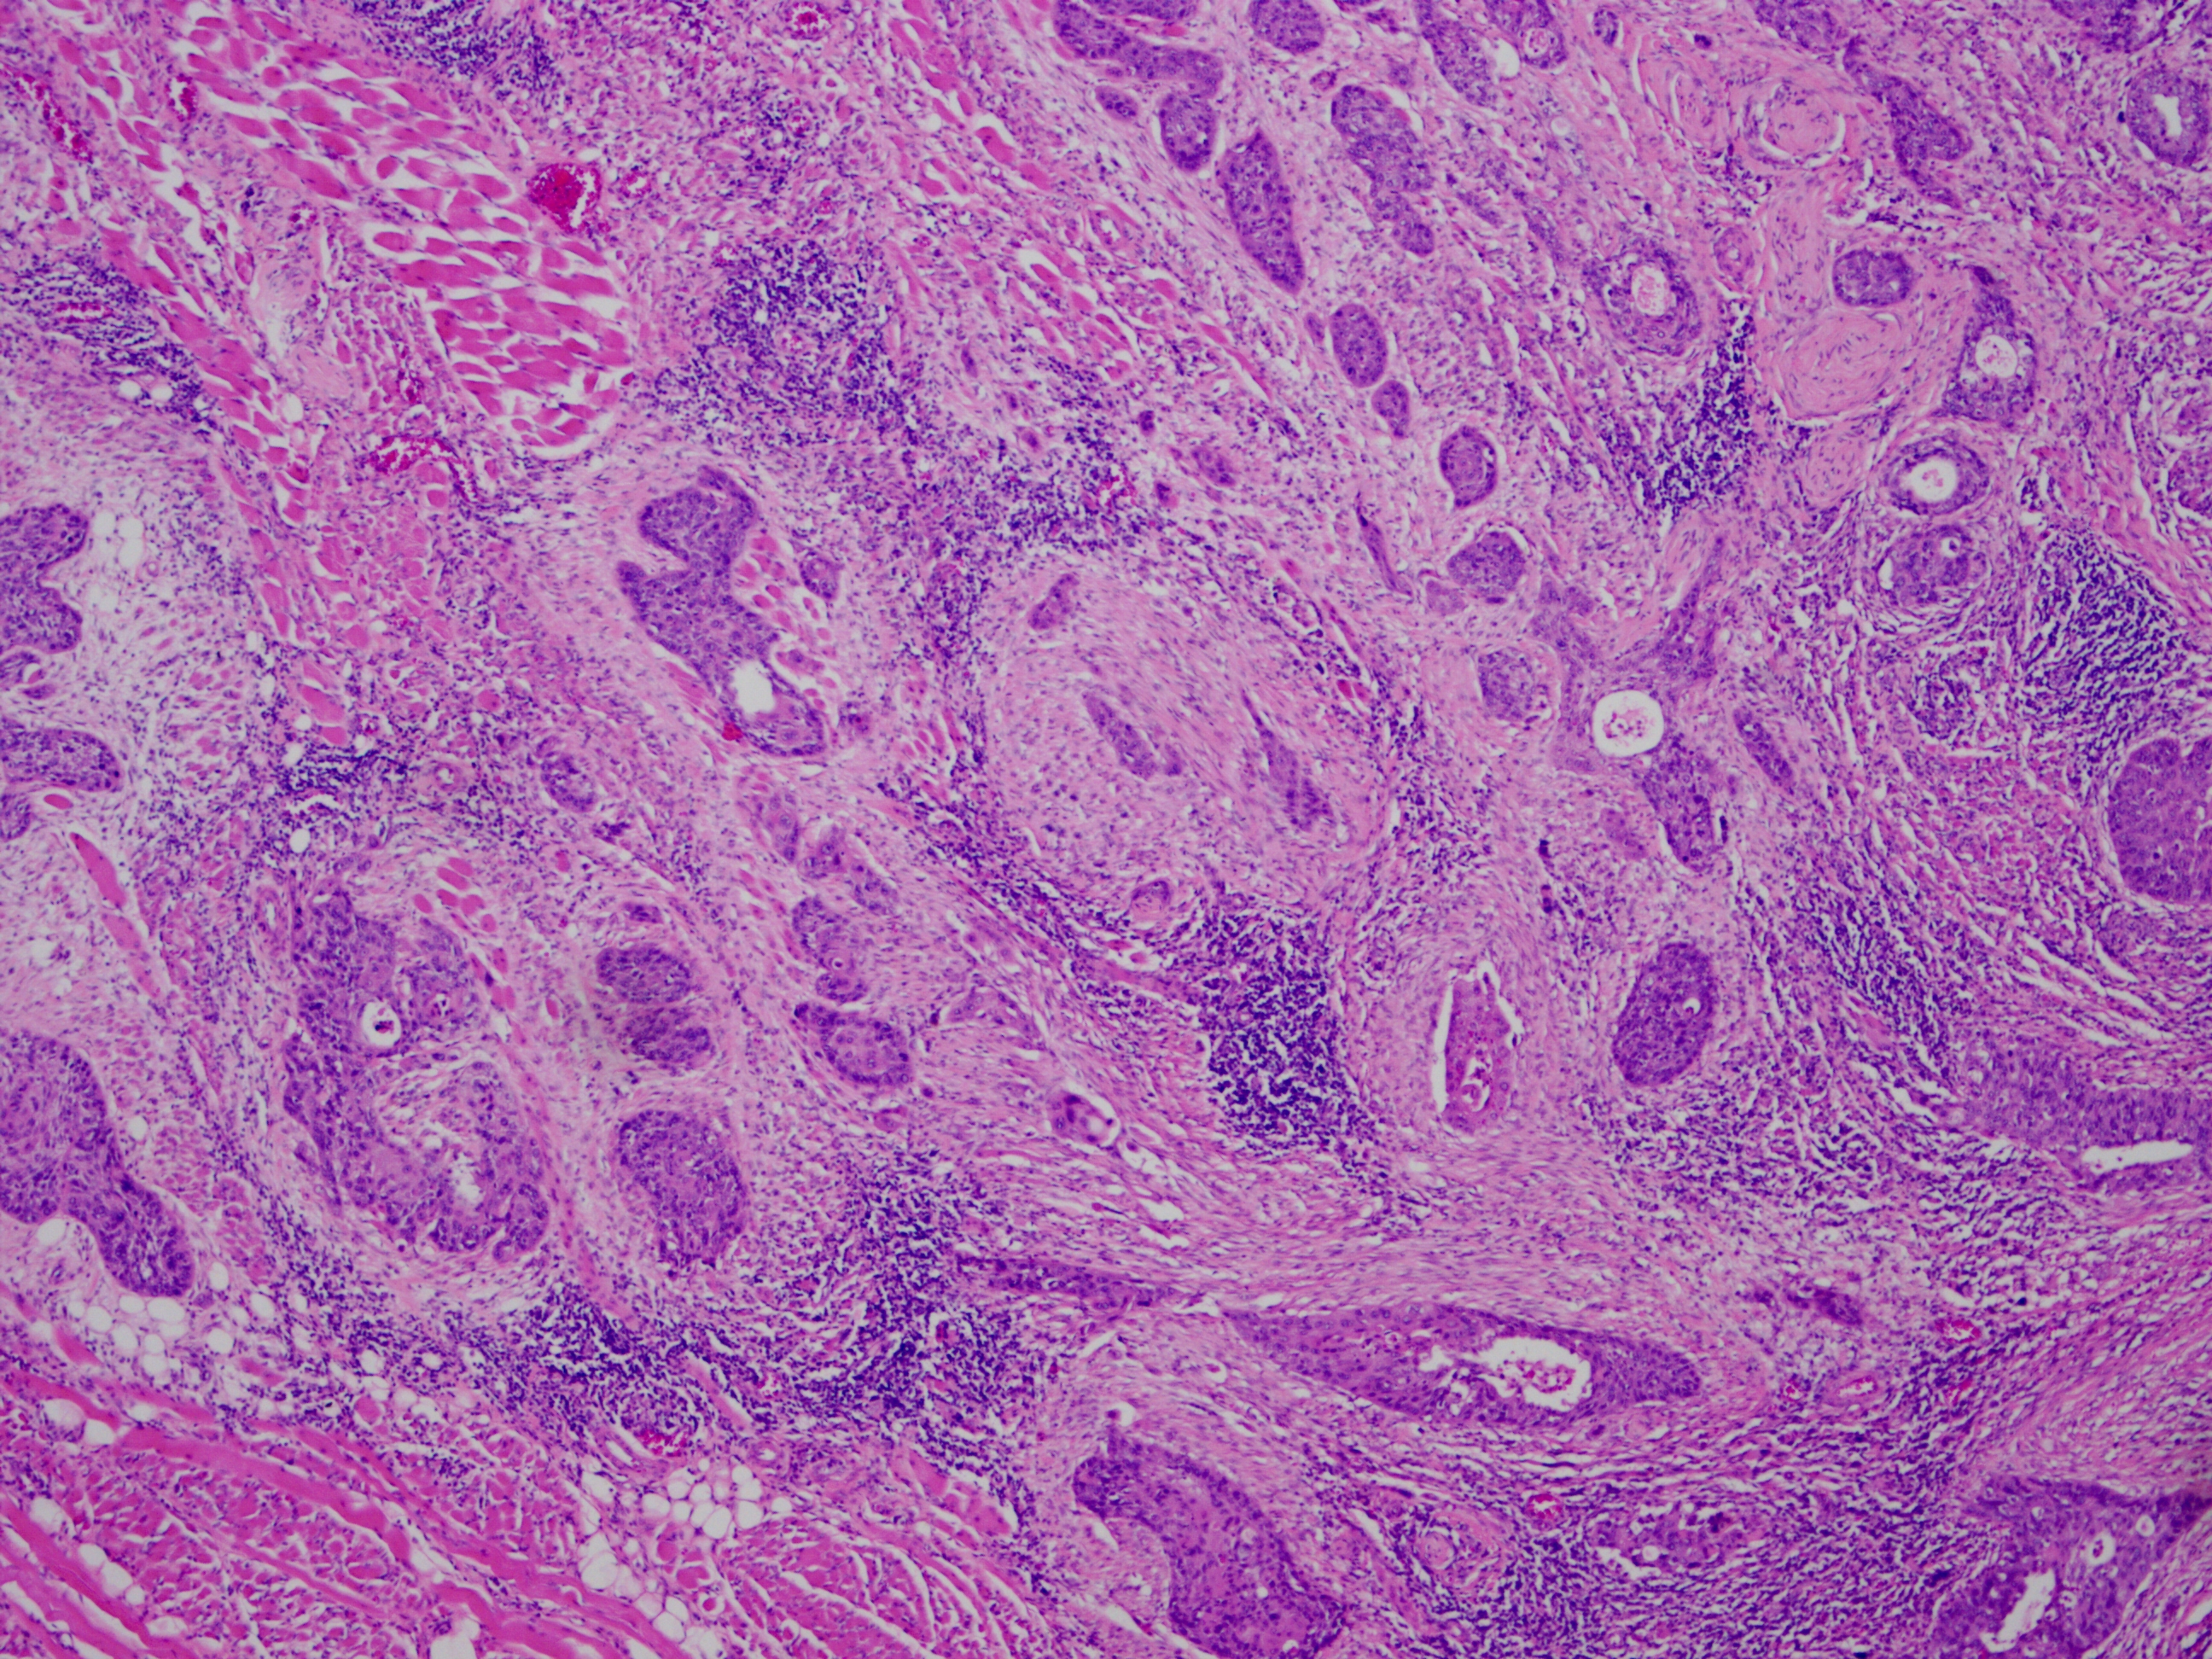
(H&E, 4x objective)
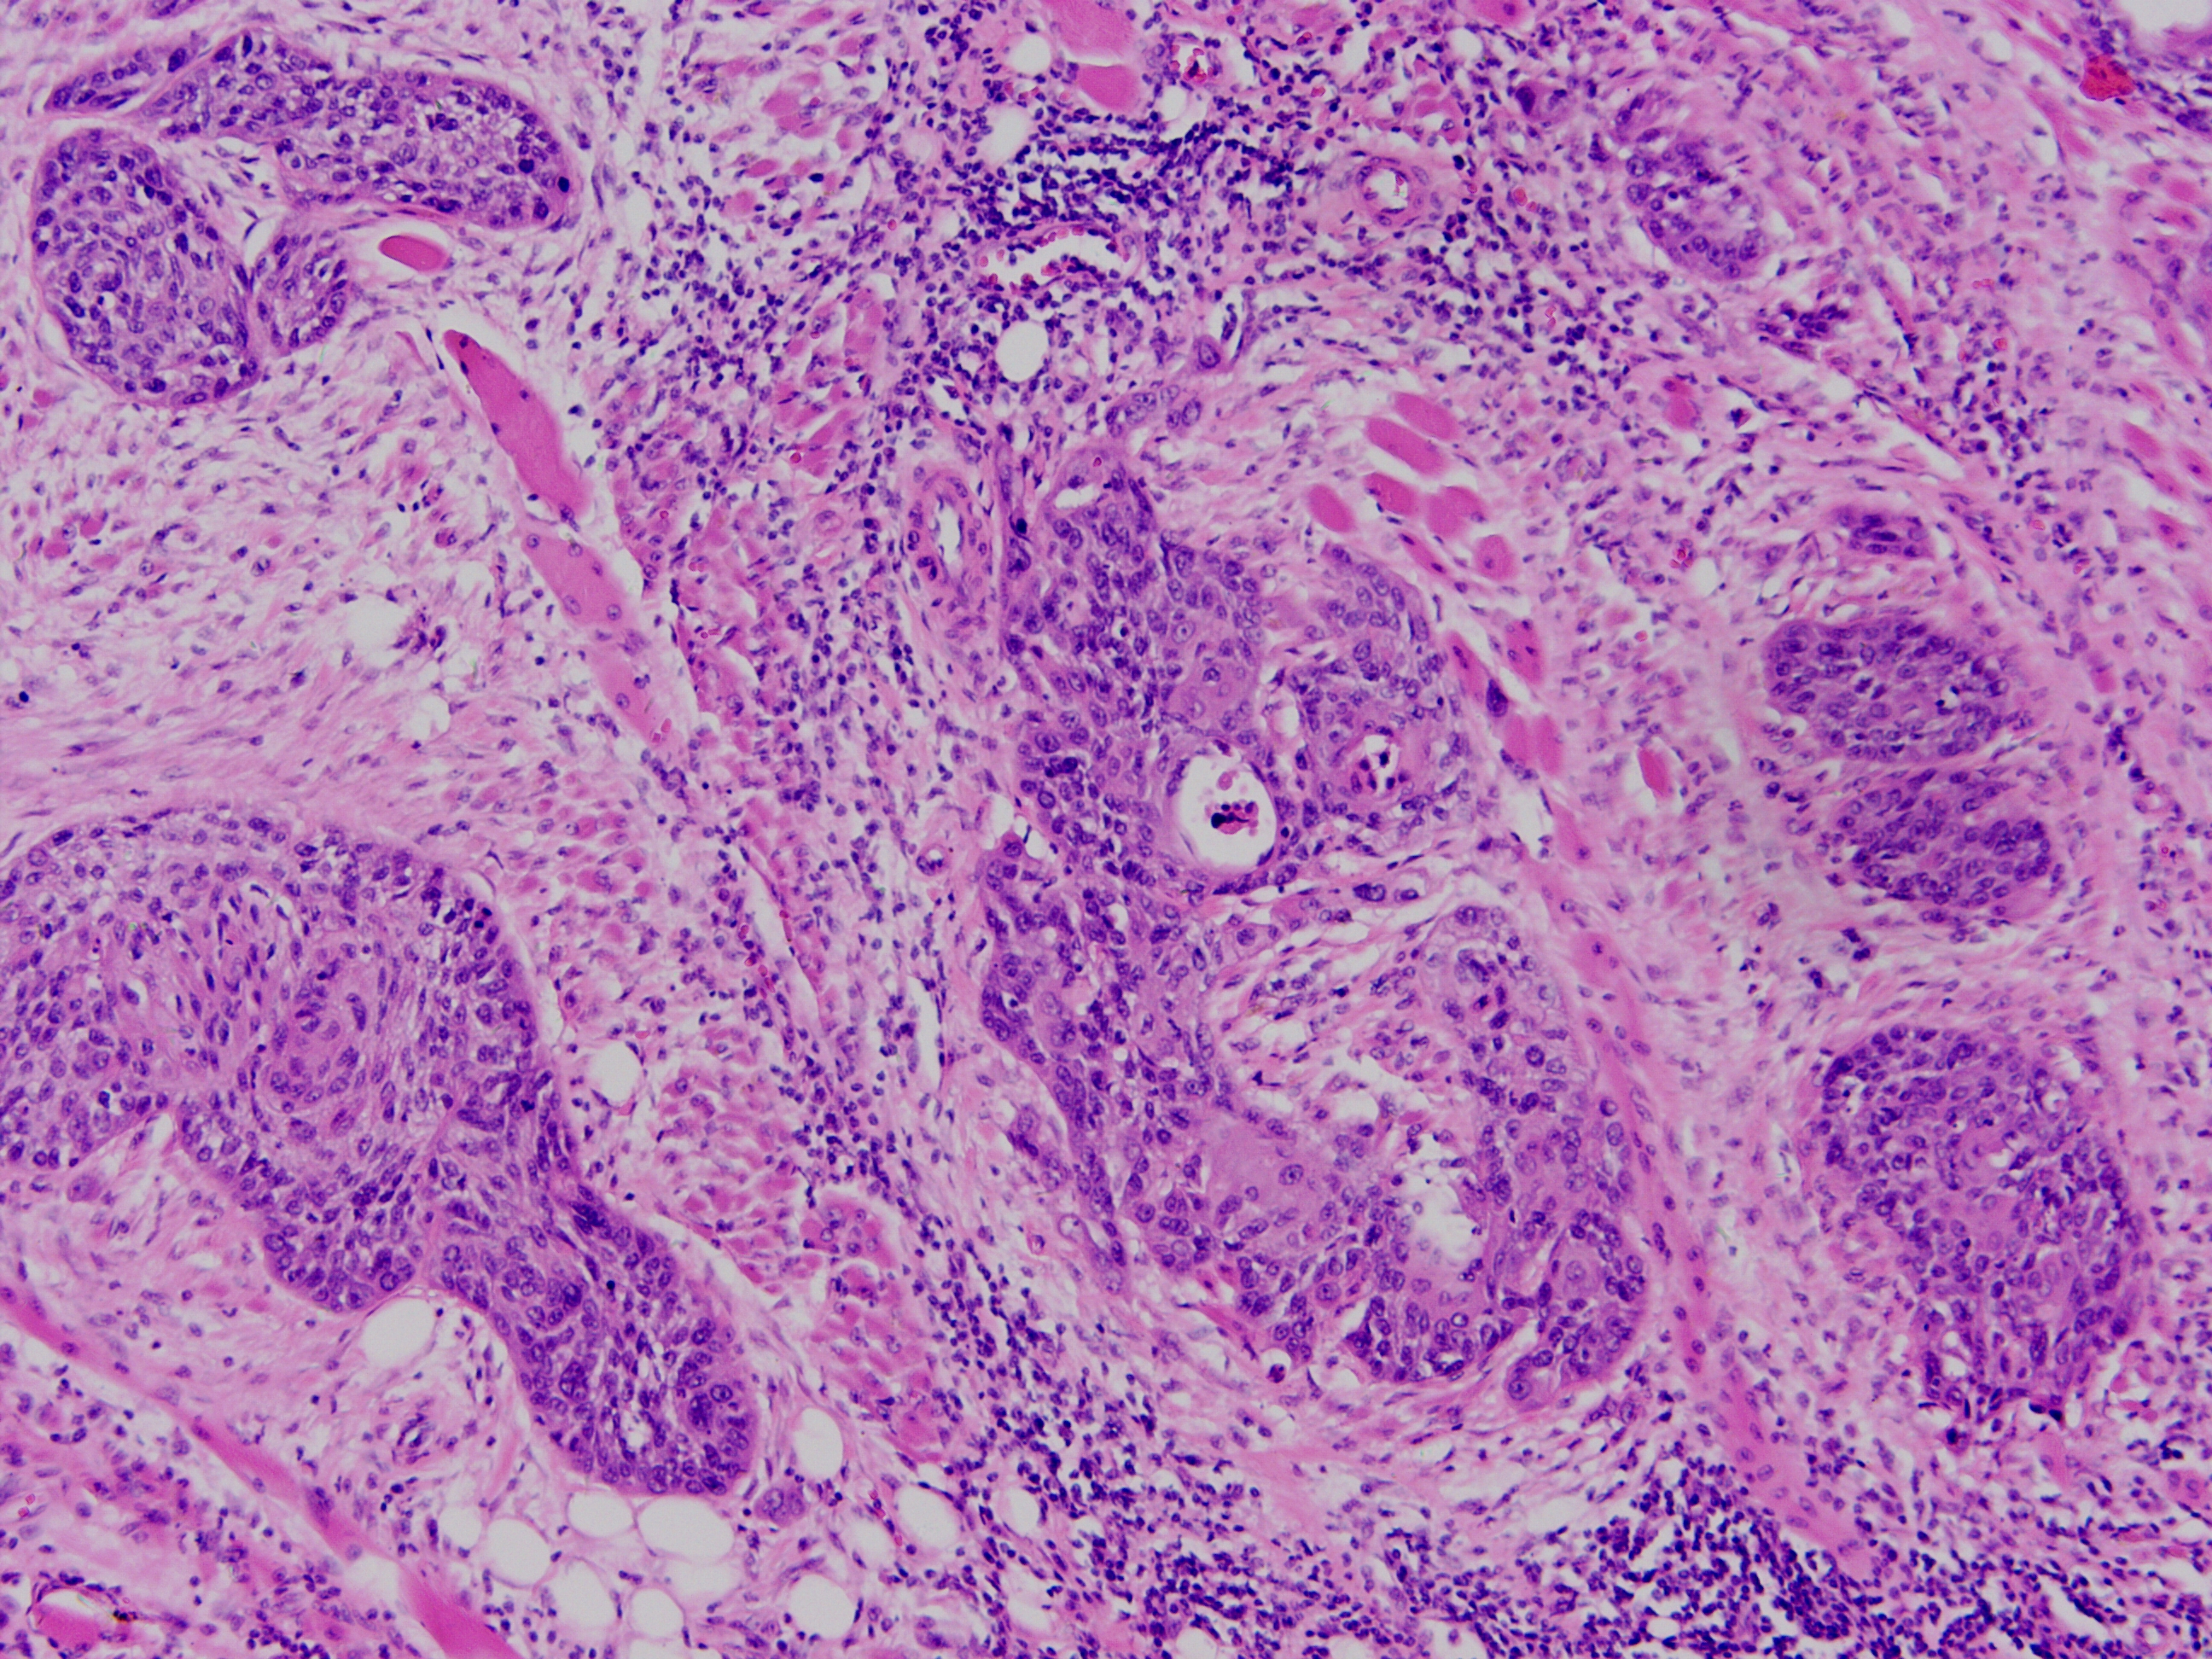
(H&E, 10x objective)
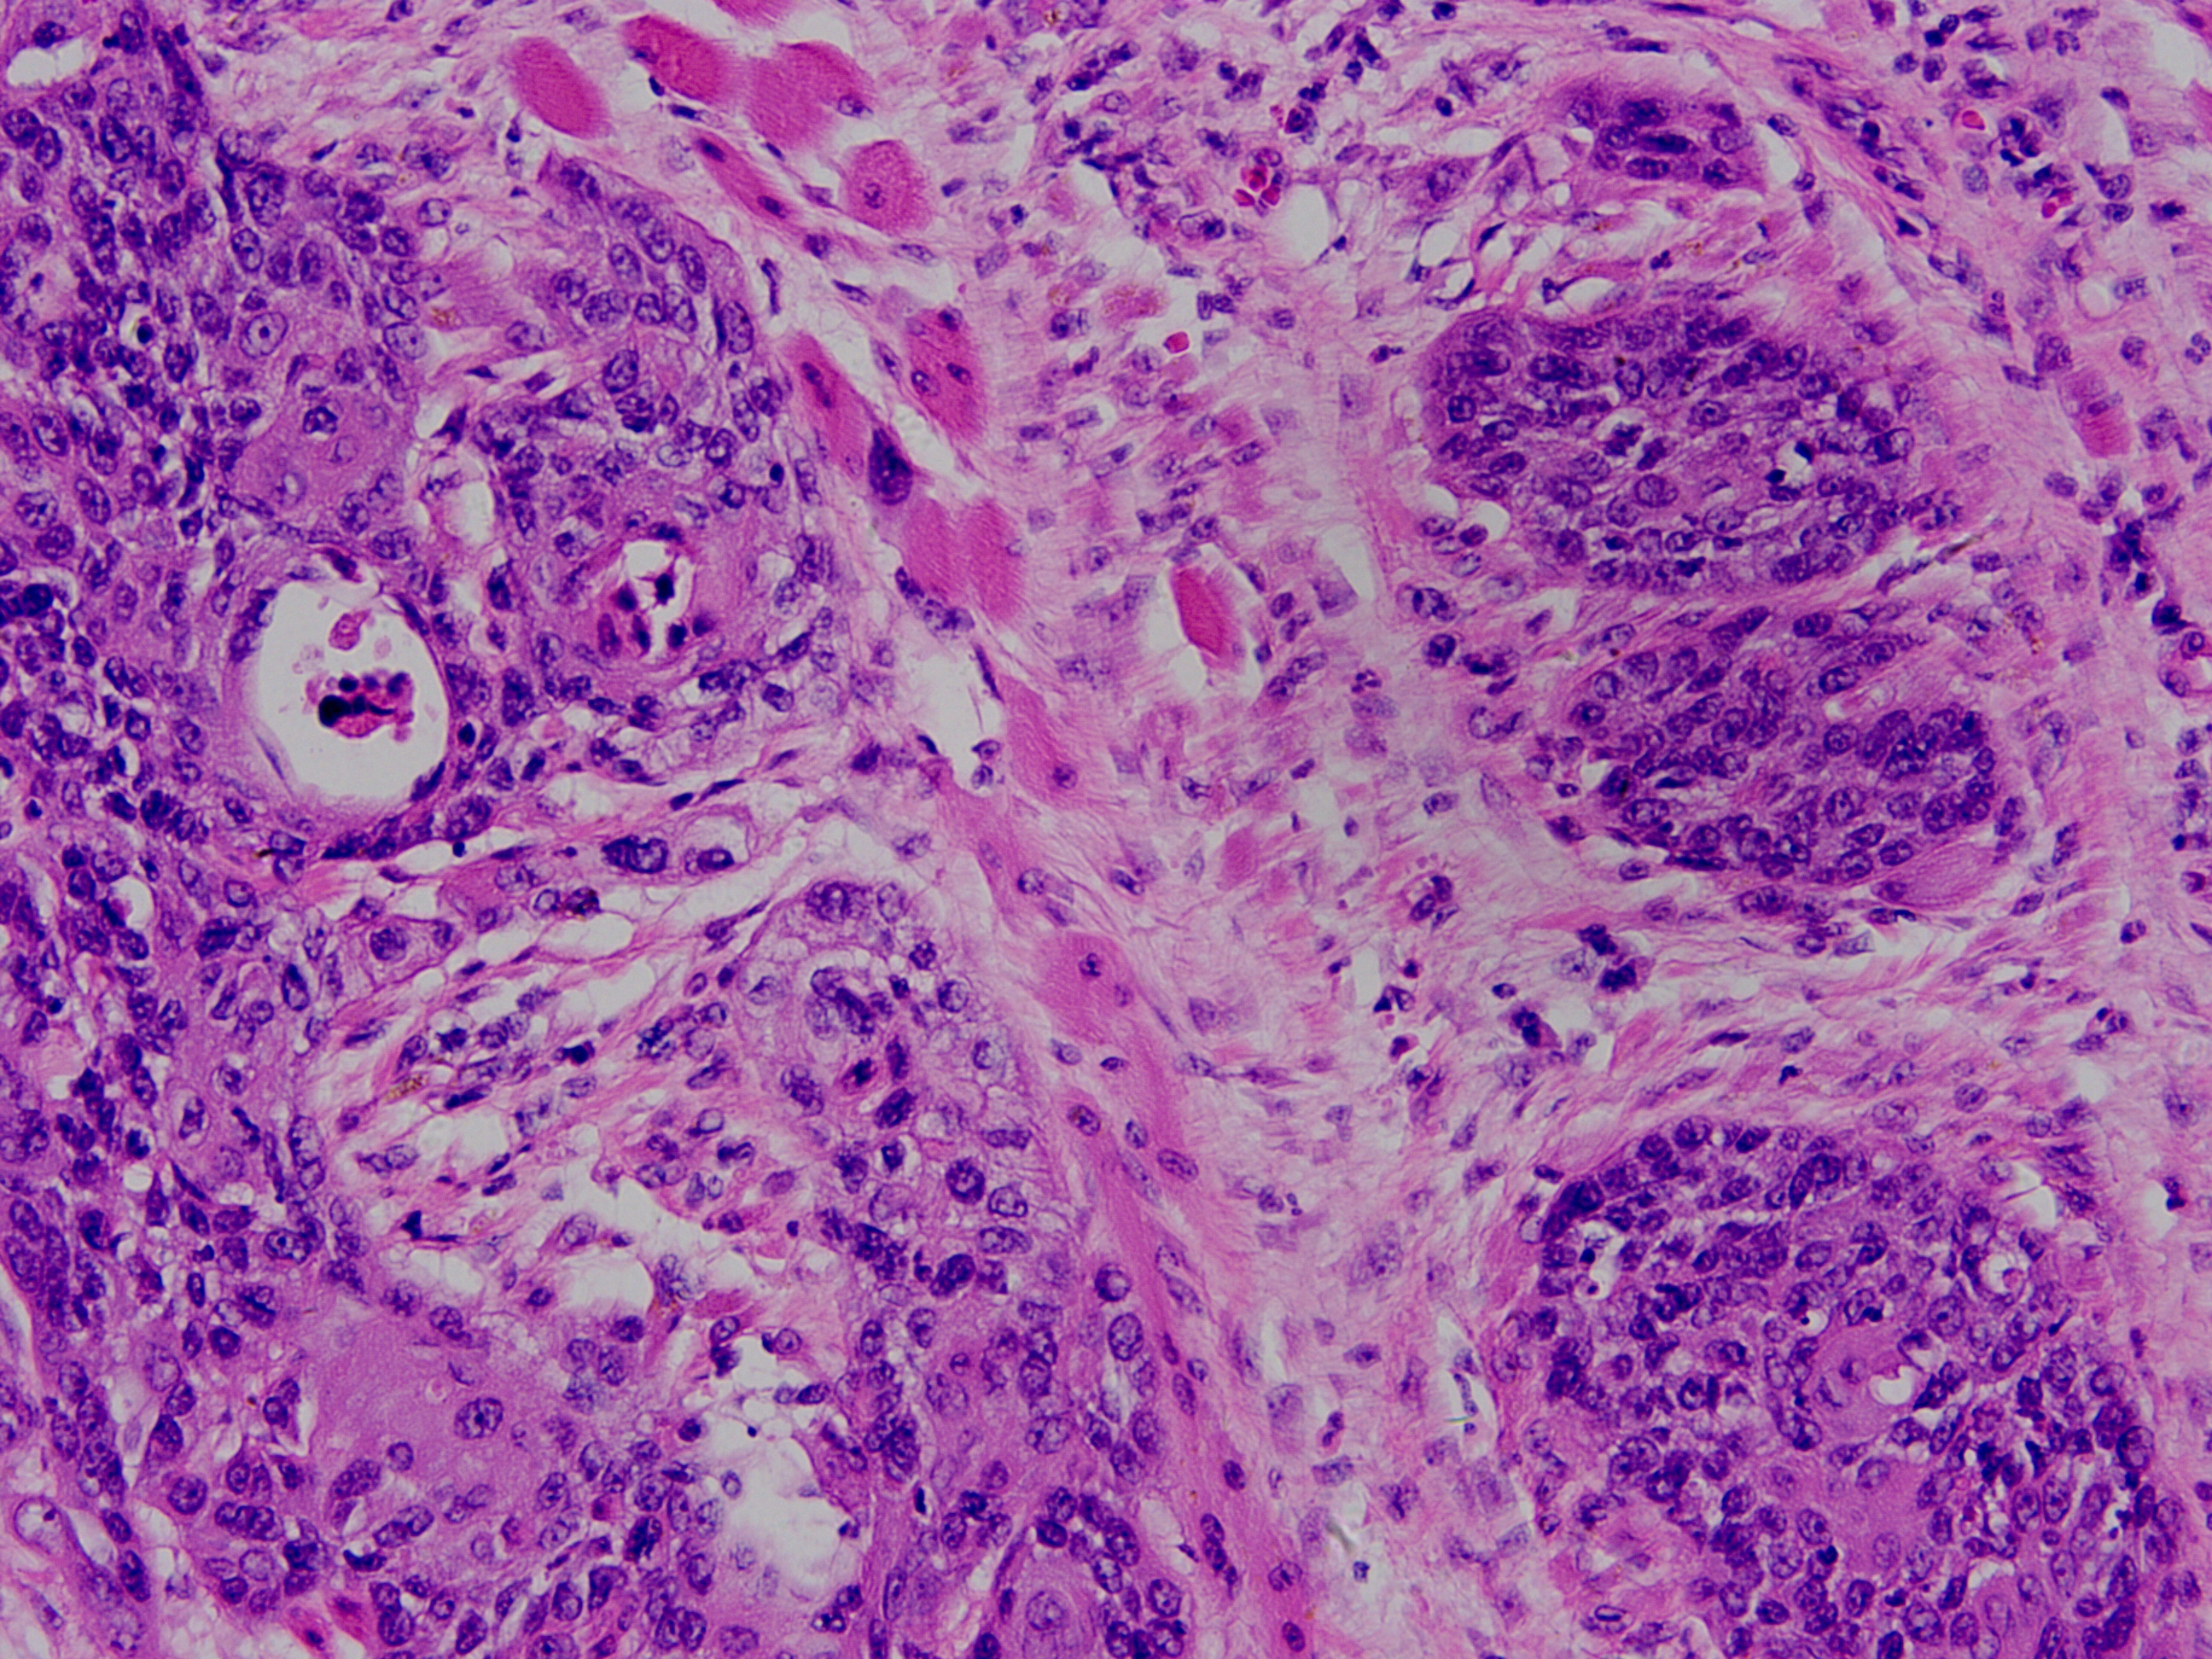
(H&E, 20x objective)
H&E-stained tissue from a patient who had surgery for a lesion of the floor of the mouth. The photos show the central part of the tumor.
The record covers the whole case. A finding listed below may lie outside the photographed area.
Diagnosis: squamous cell carcinoma
Differentiation: moderately differentiated
Vascular invasion: none recorded
Perineural invasion: yes
Lymph node metastasis: none recorded
Surgical margin: positive